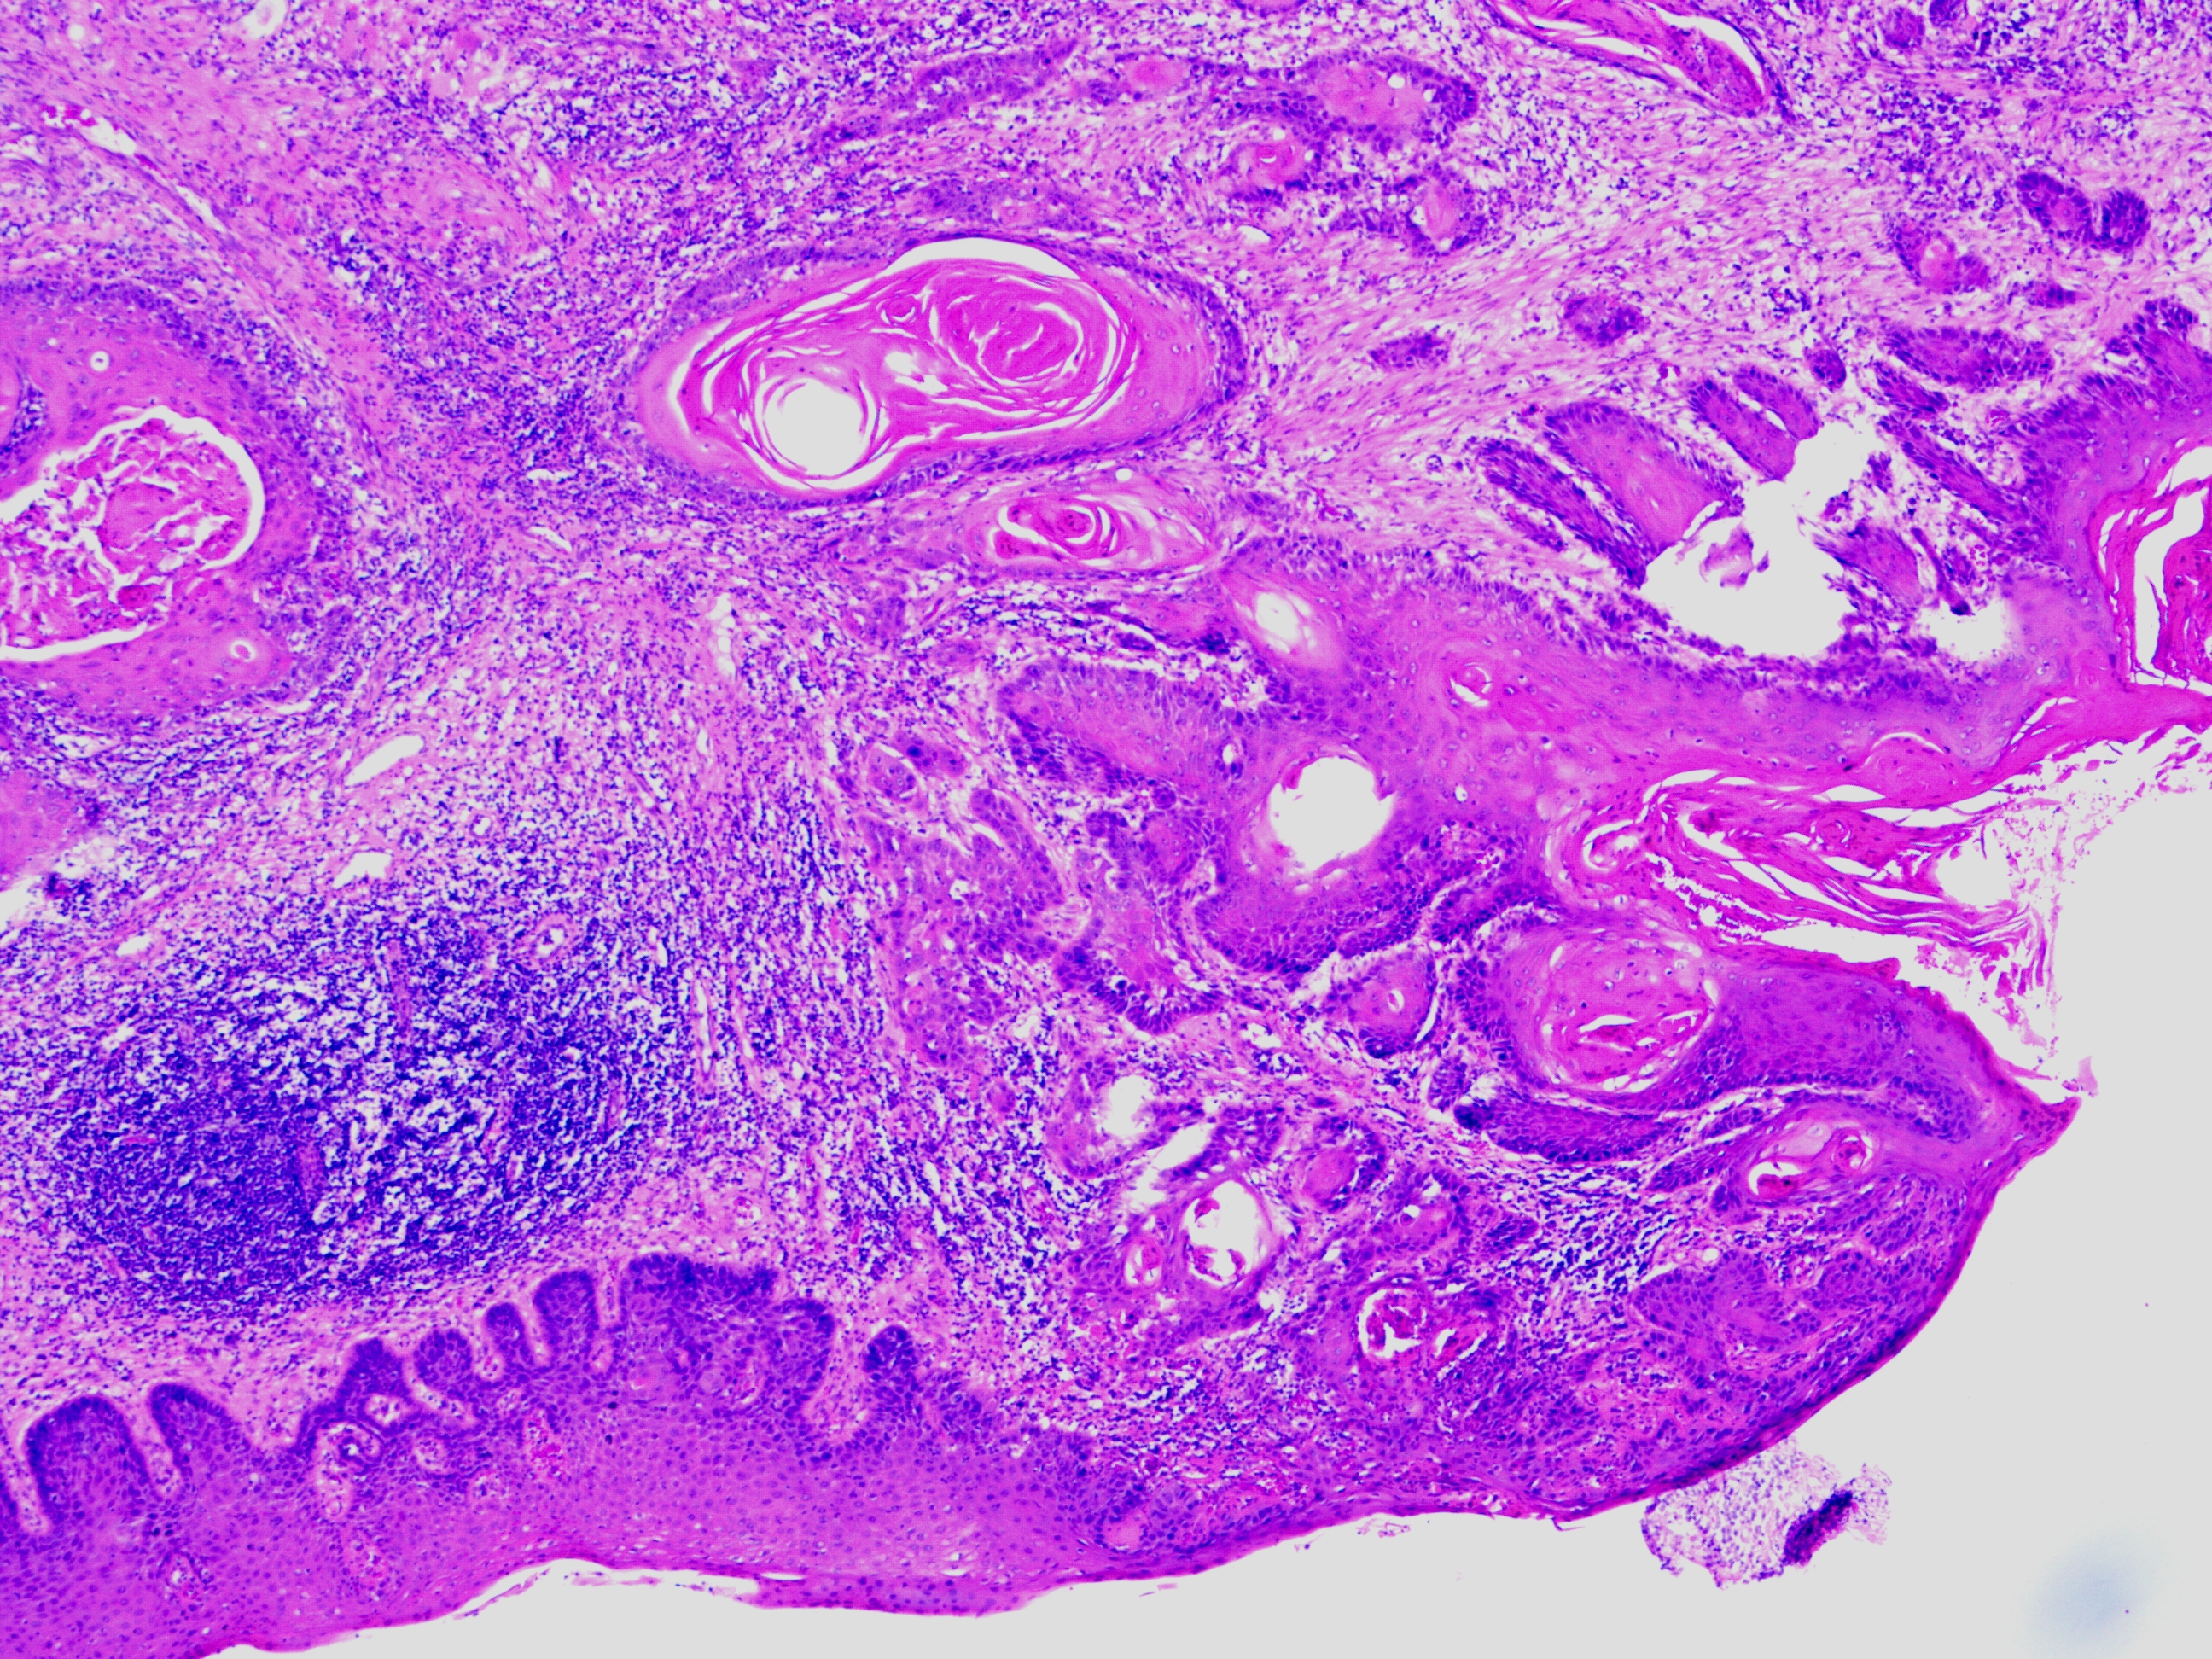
(H&E, original magnification ×40)
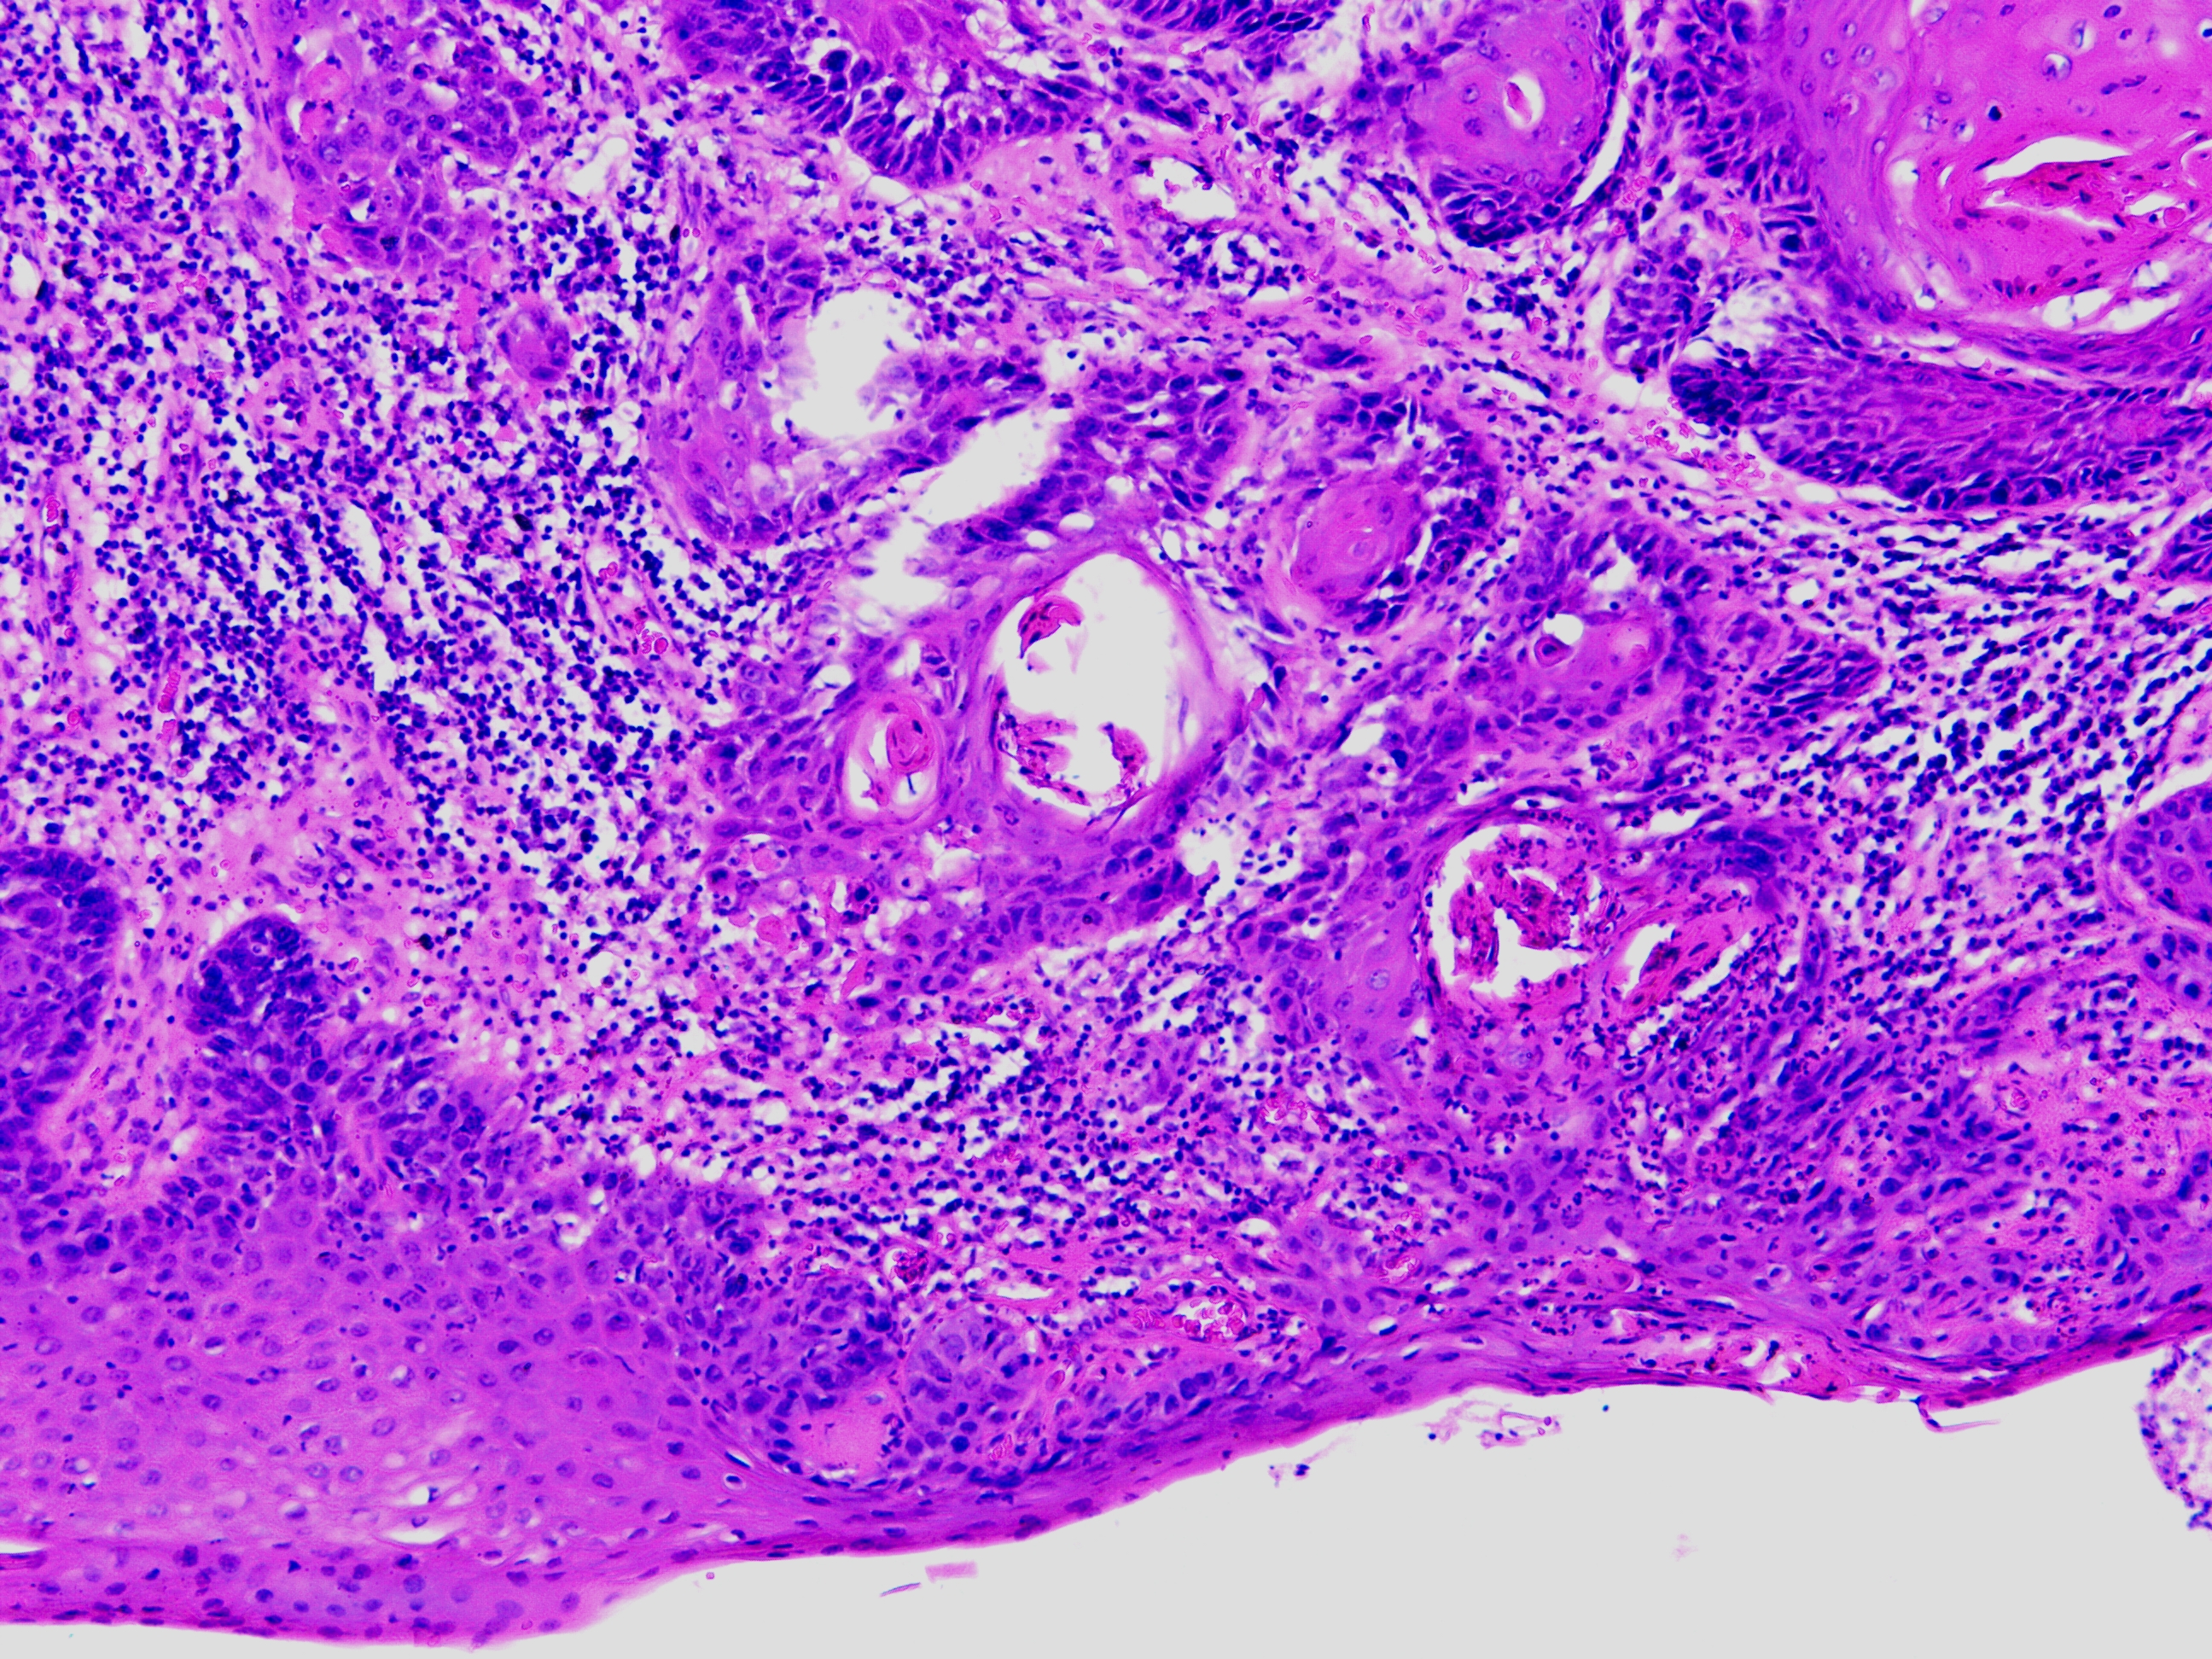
(H&E, original magnification ×100)
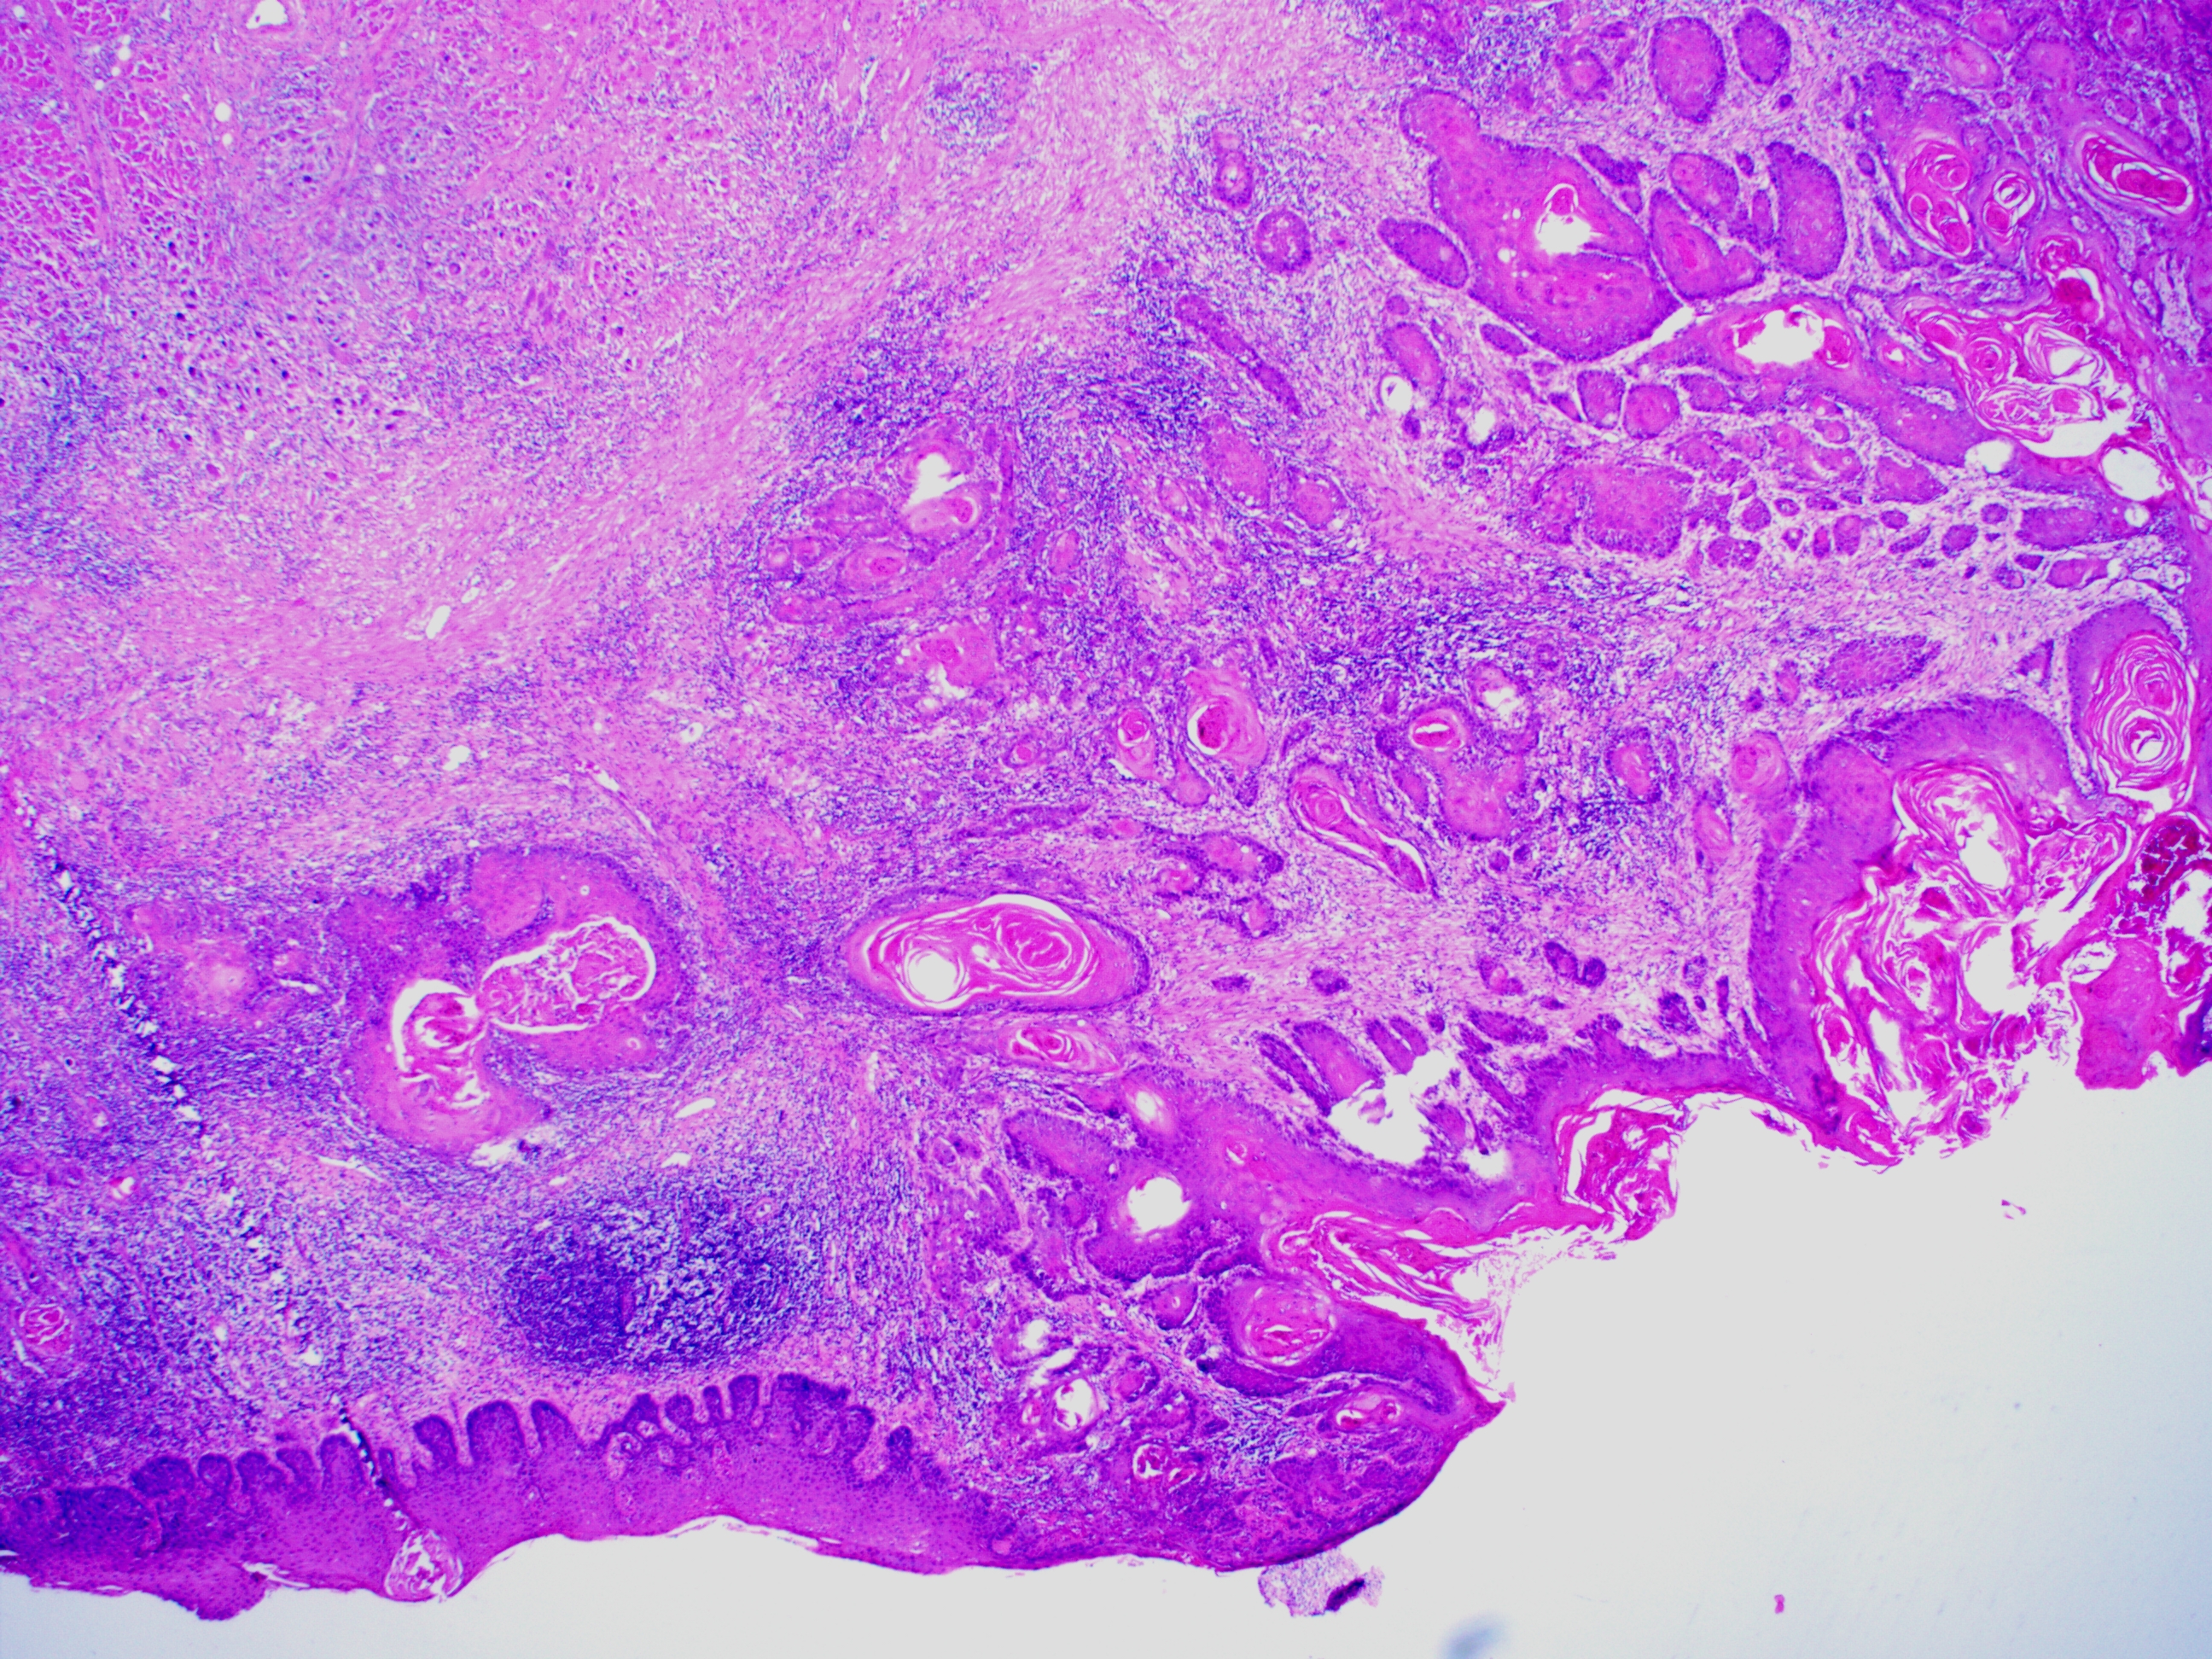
(H&E, original magnification ×20)
Paraffin section from the tongue, H&E: three microscope photos from the lesion.
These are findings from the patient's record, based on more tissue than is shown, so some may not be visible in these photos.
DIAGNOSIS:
Oral squamous cell carcinoma, moderately differentiated.
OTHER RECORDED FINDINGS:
There is no record of vascular invasion, perineural invasion or regional lymph node metastasis. The resection margin was recorded as negative.